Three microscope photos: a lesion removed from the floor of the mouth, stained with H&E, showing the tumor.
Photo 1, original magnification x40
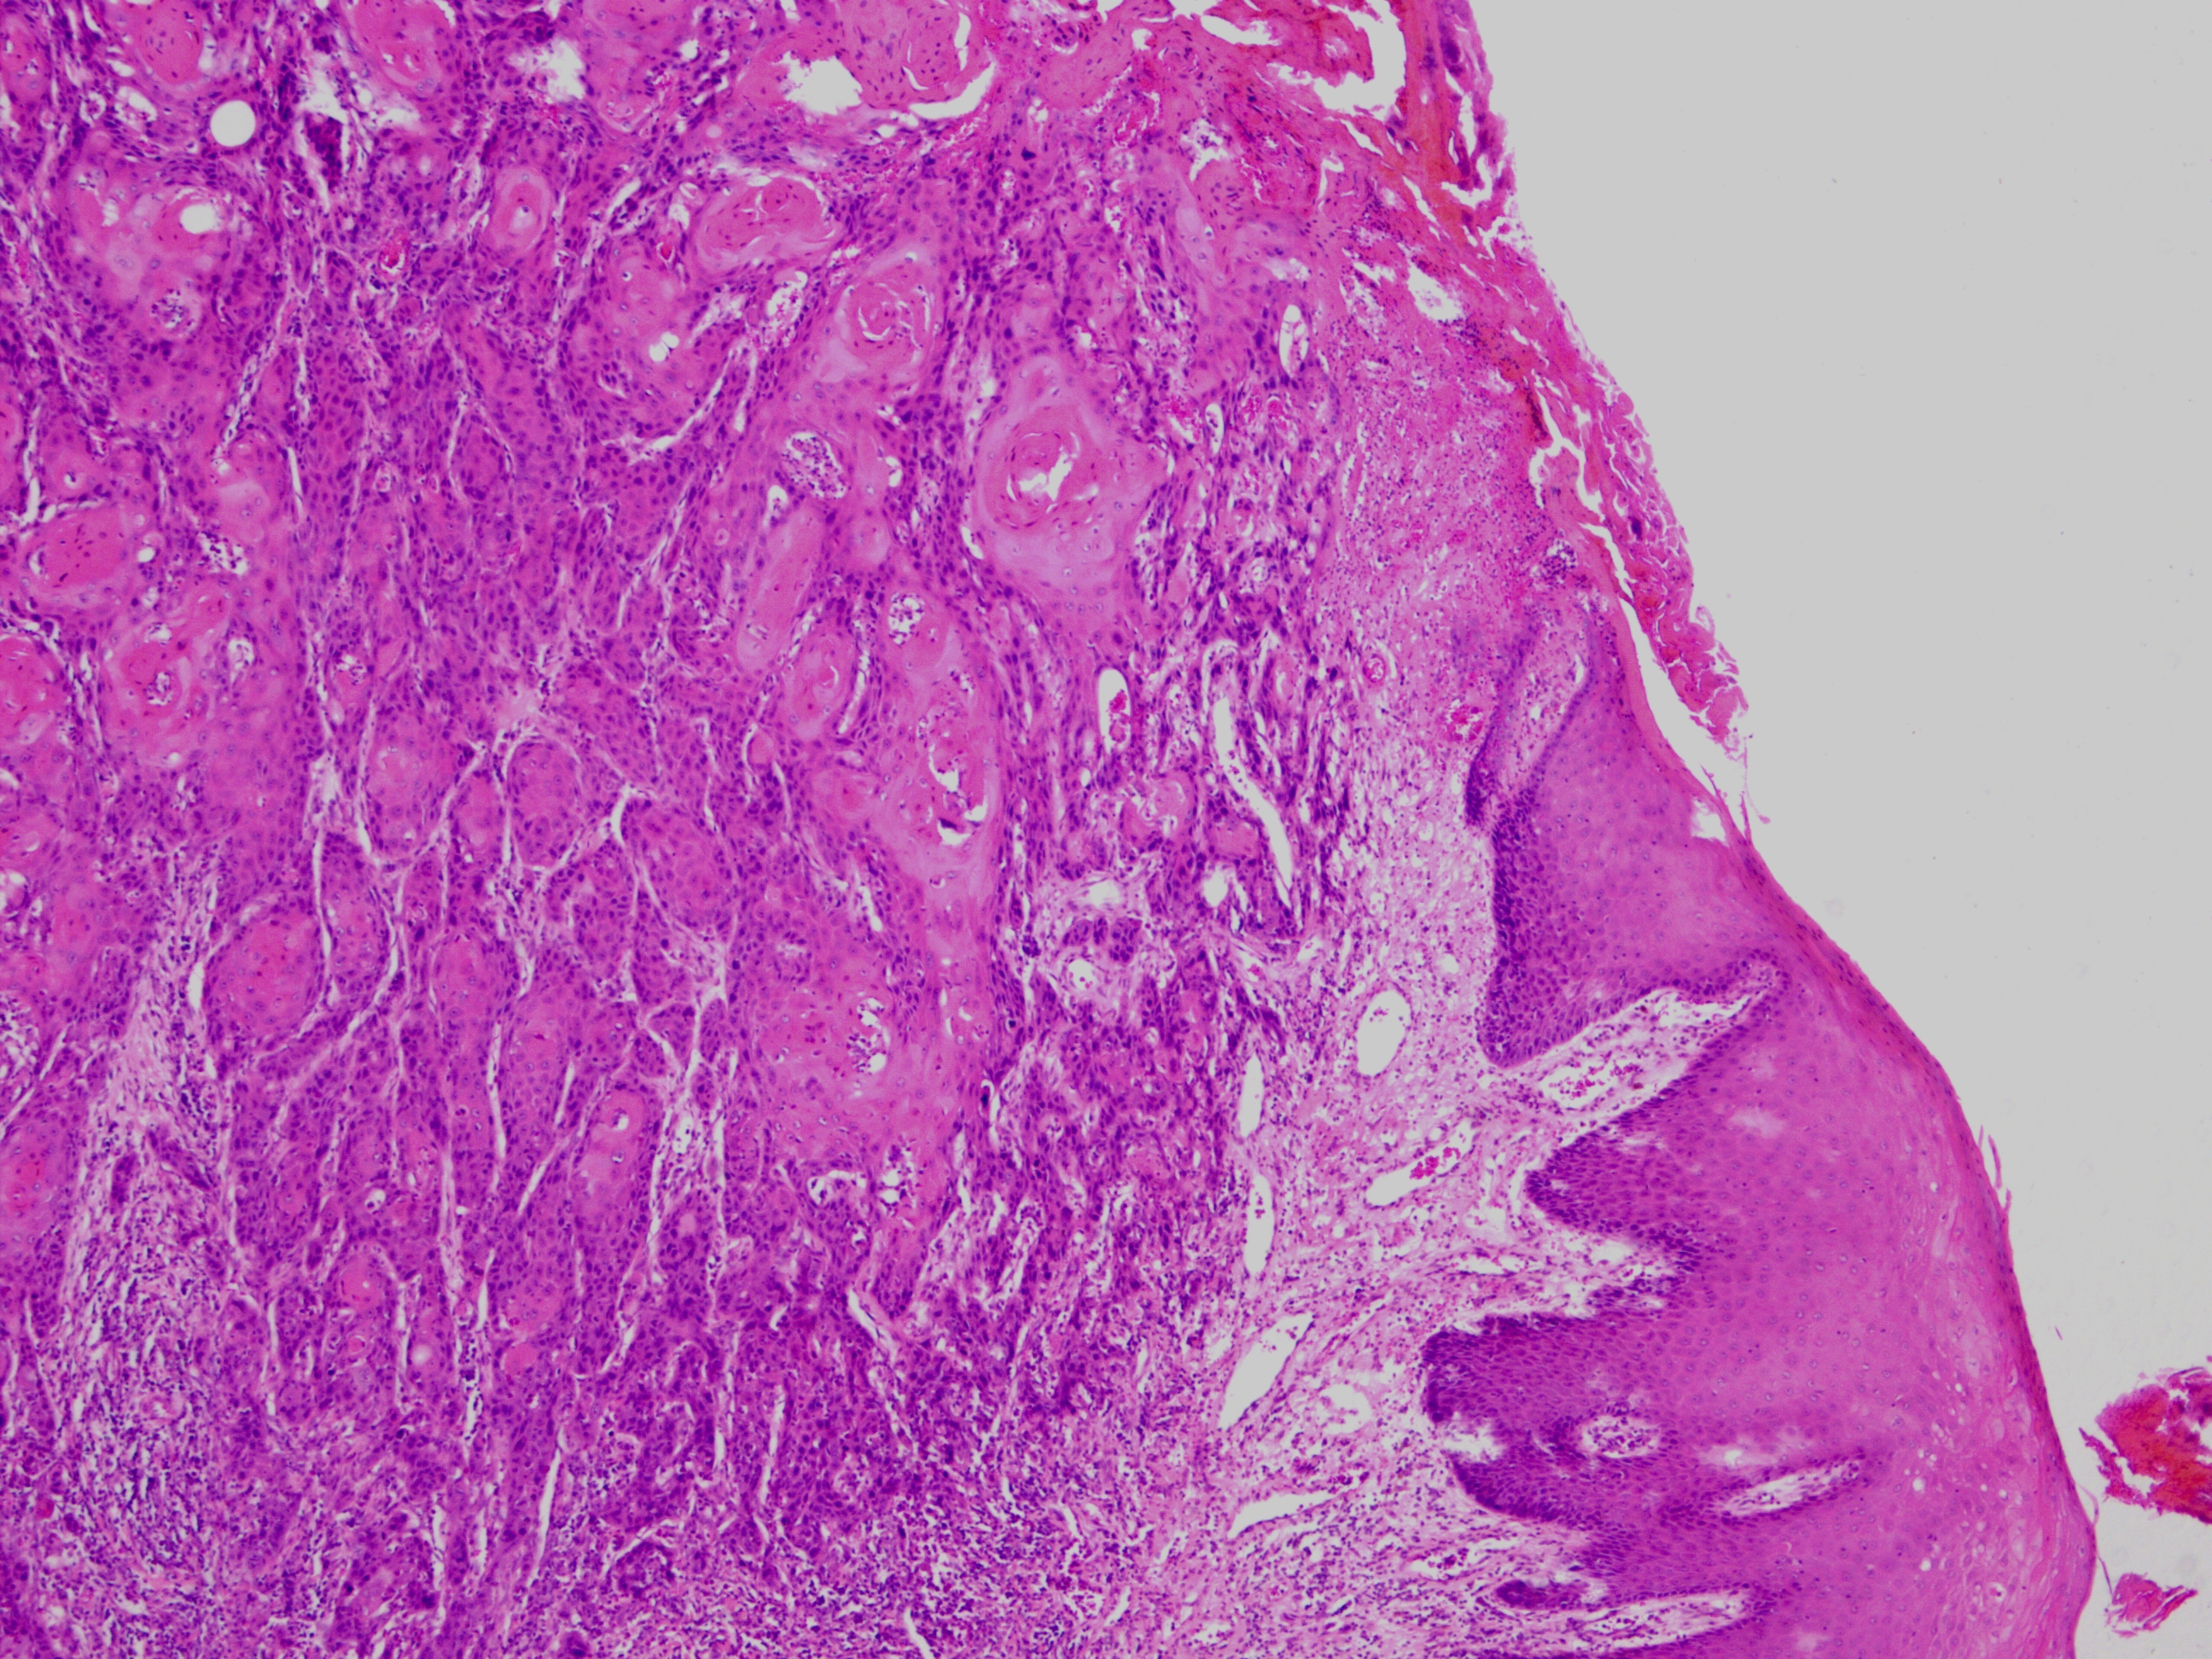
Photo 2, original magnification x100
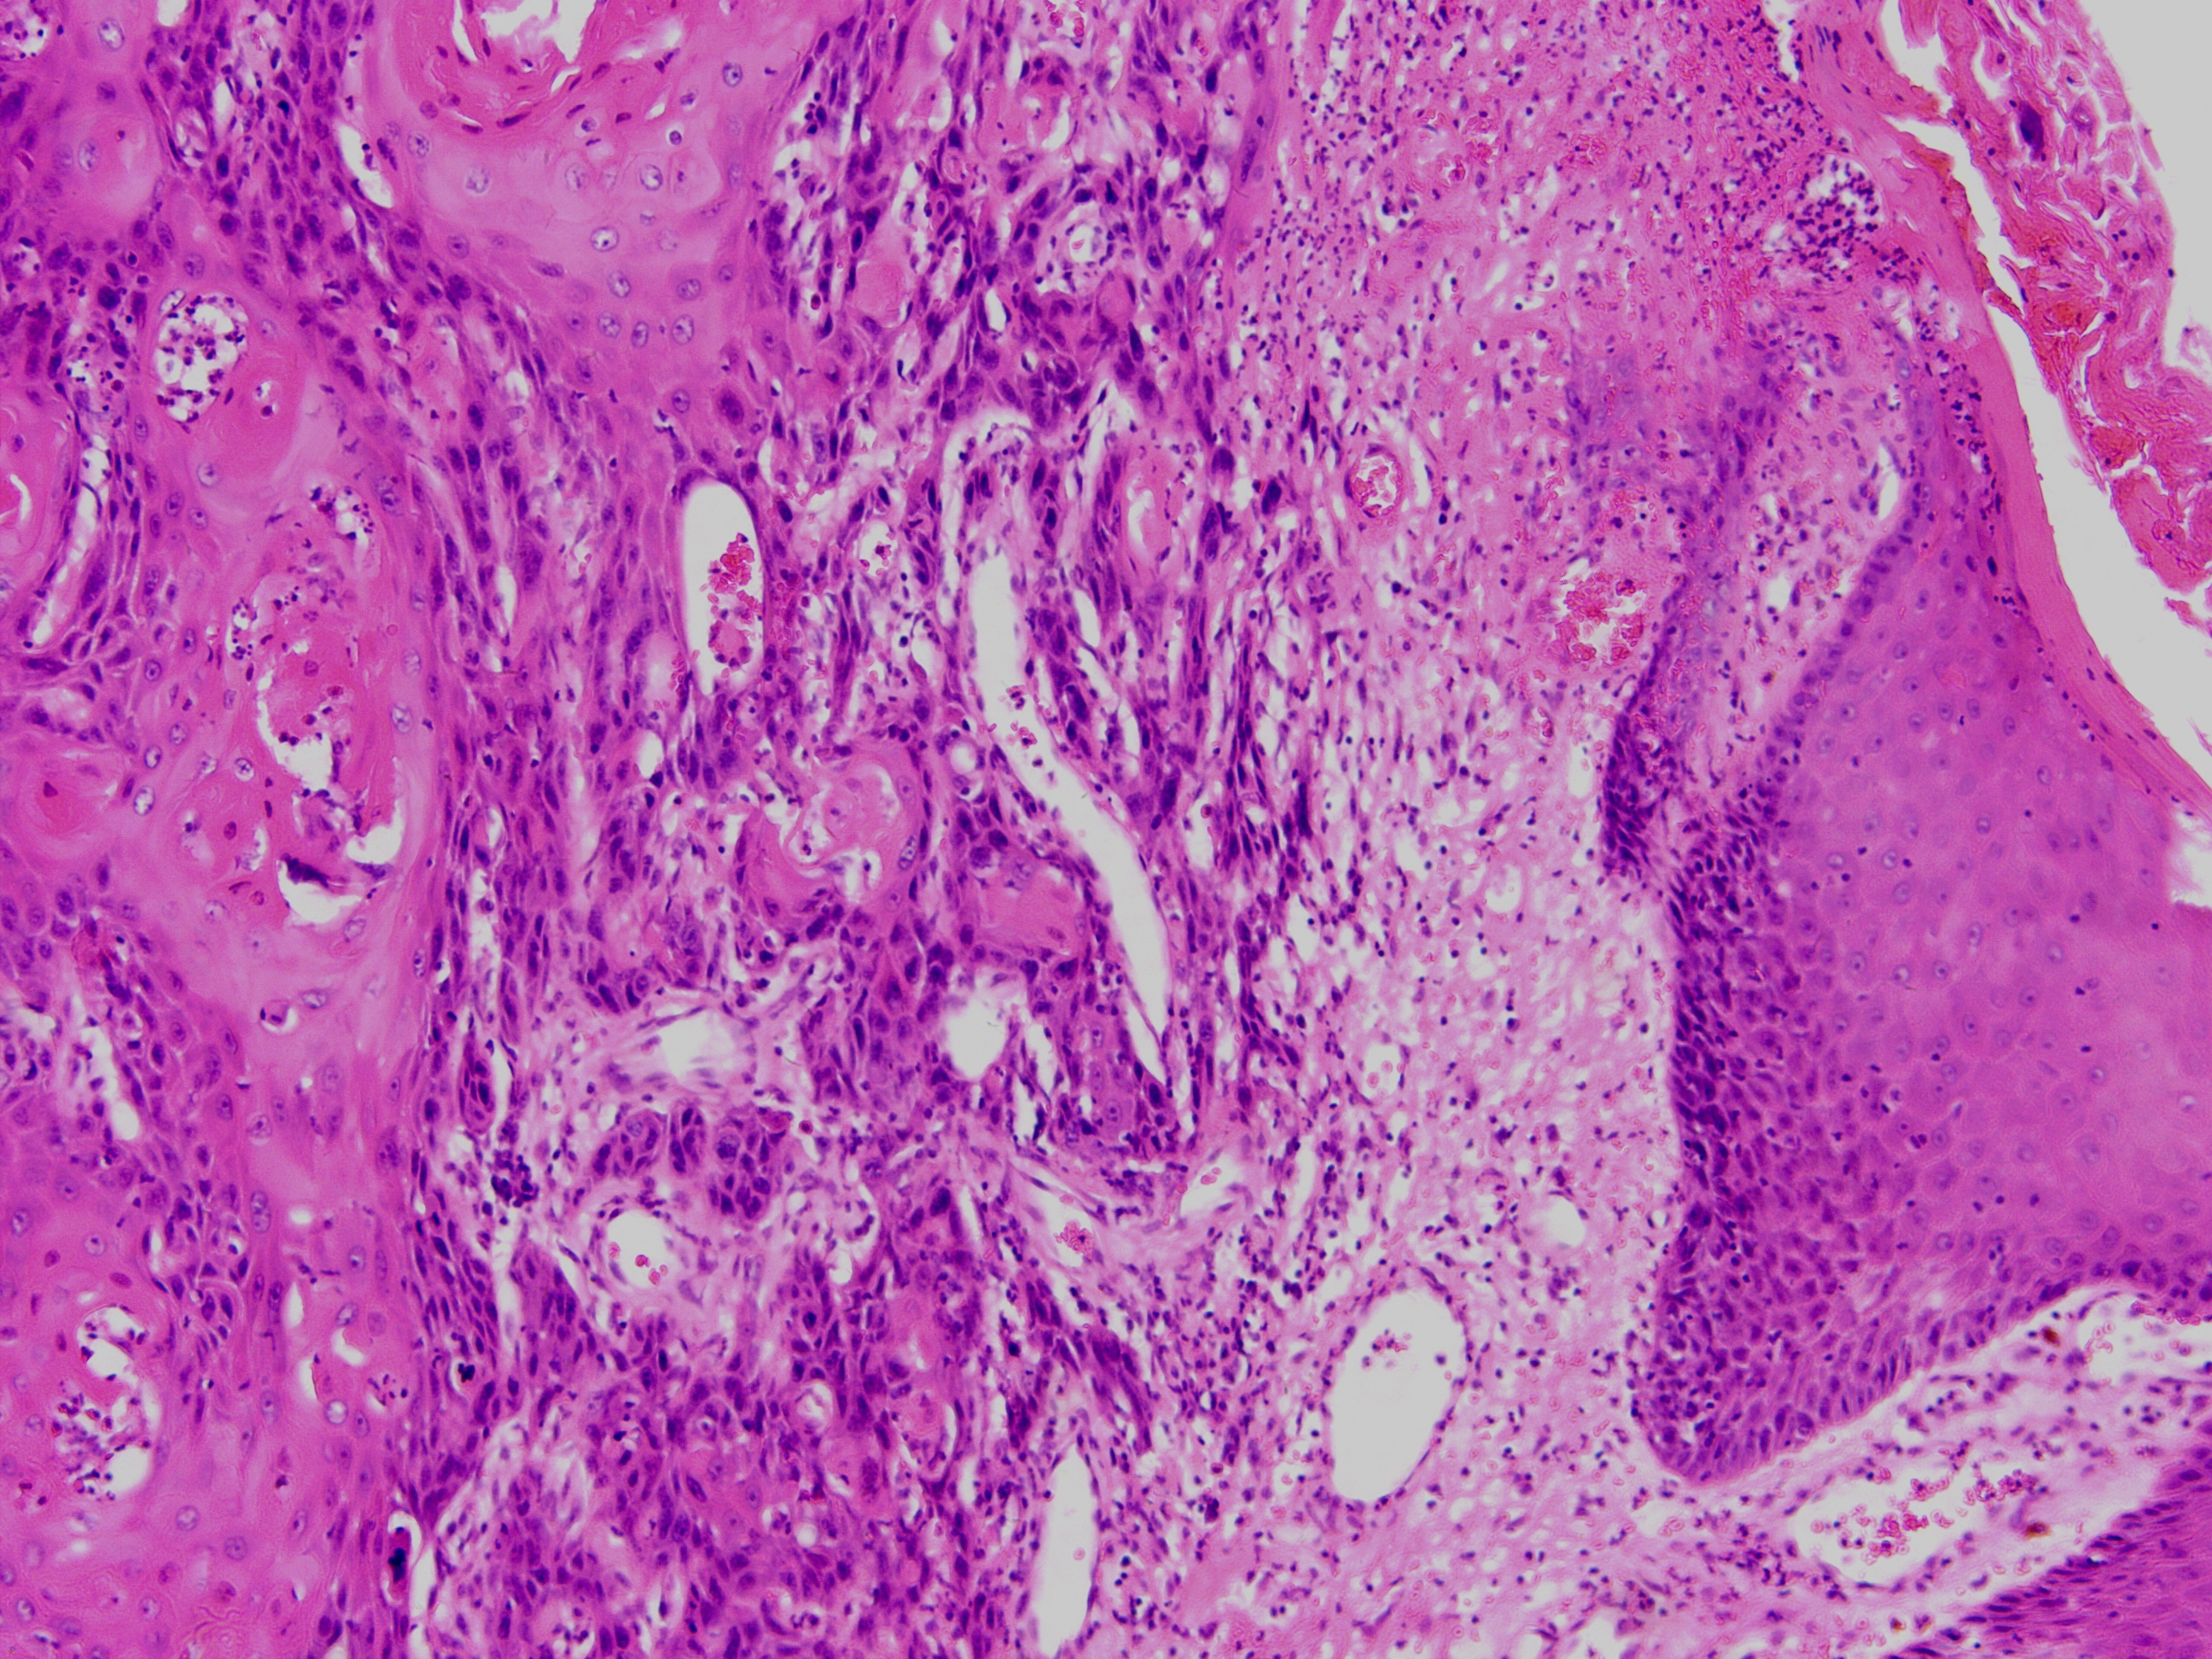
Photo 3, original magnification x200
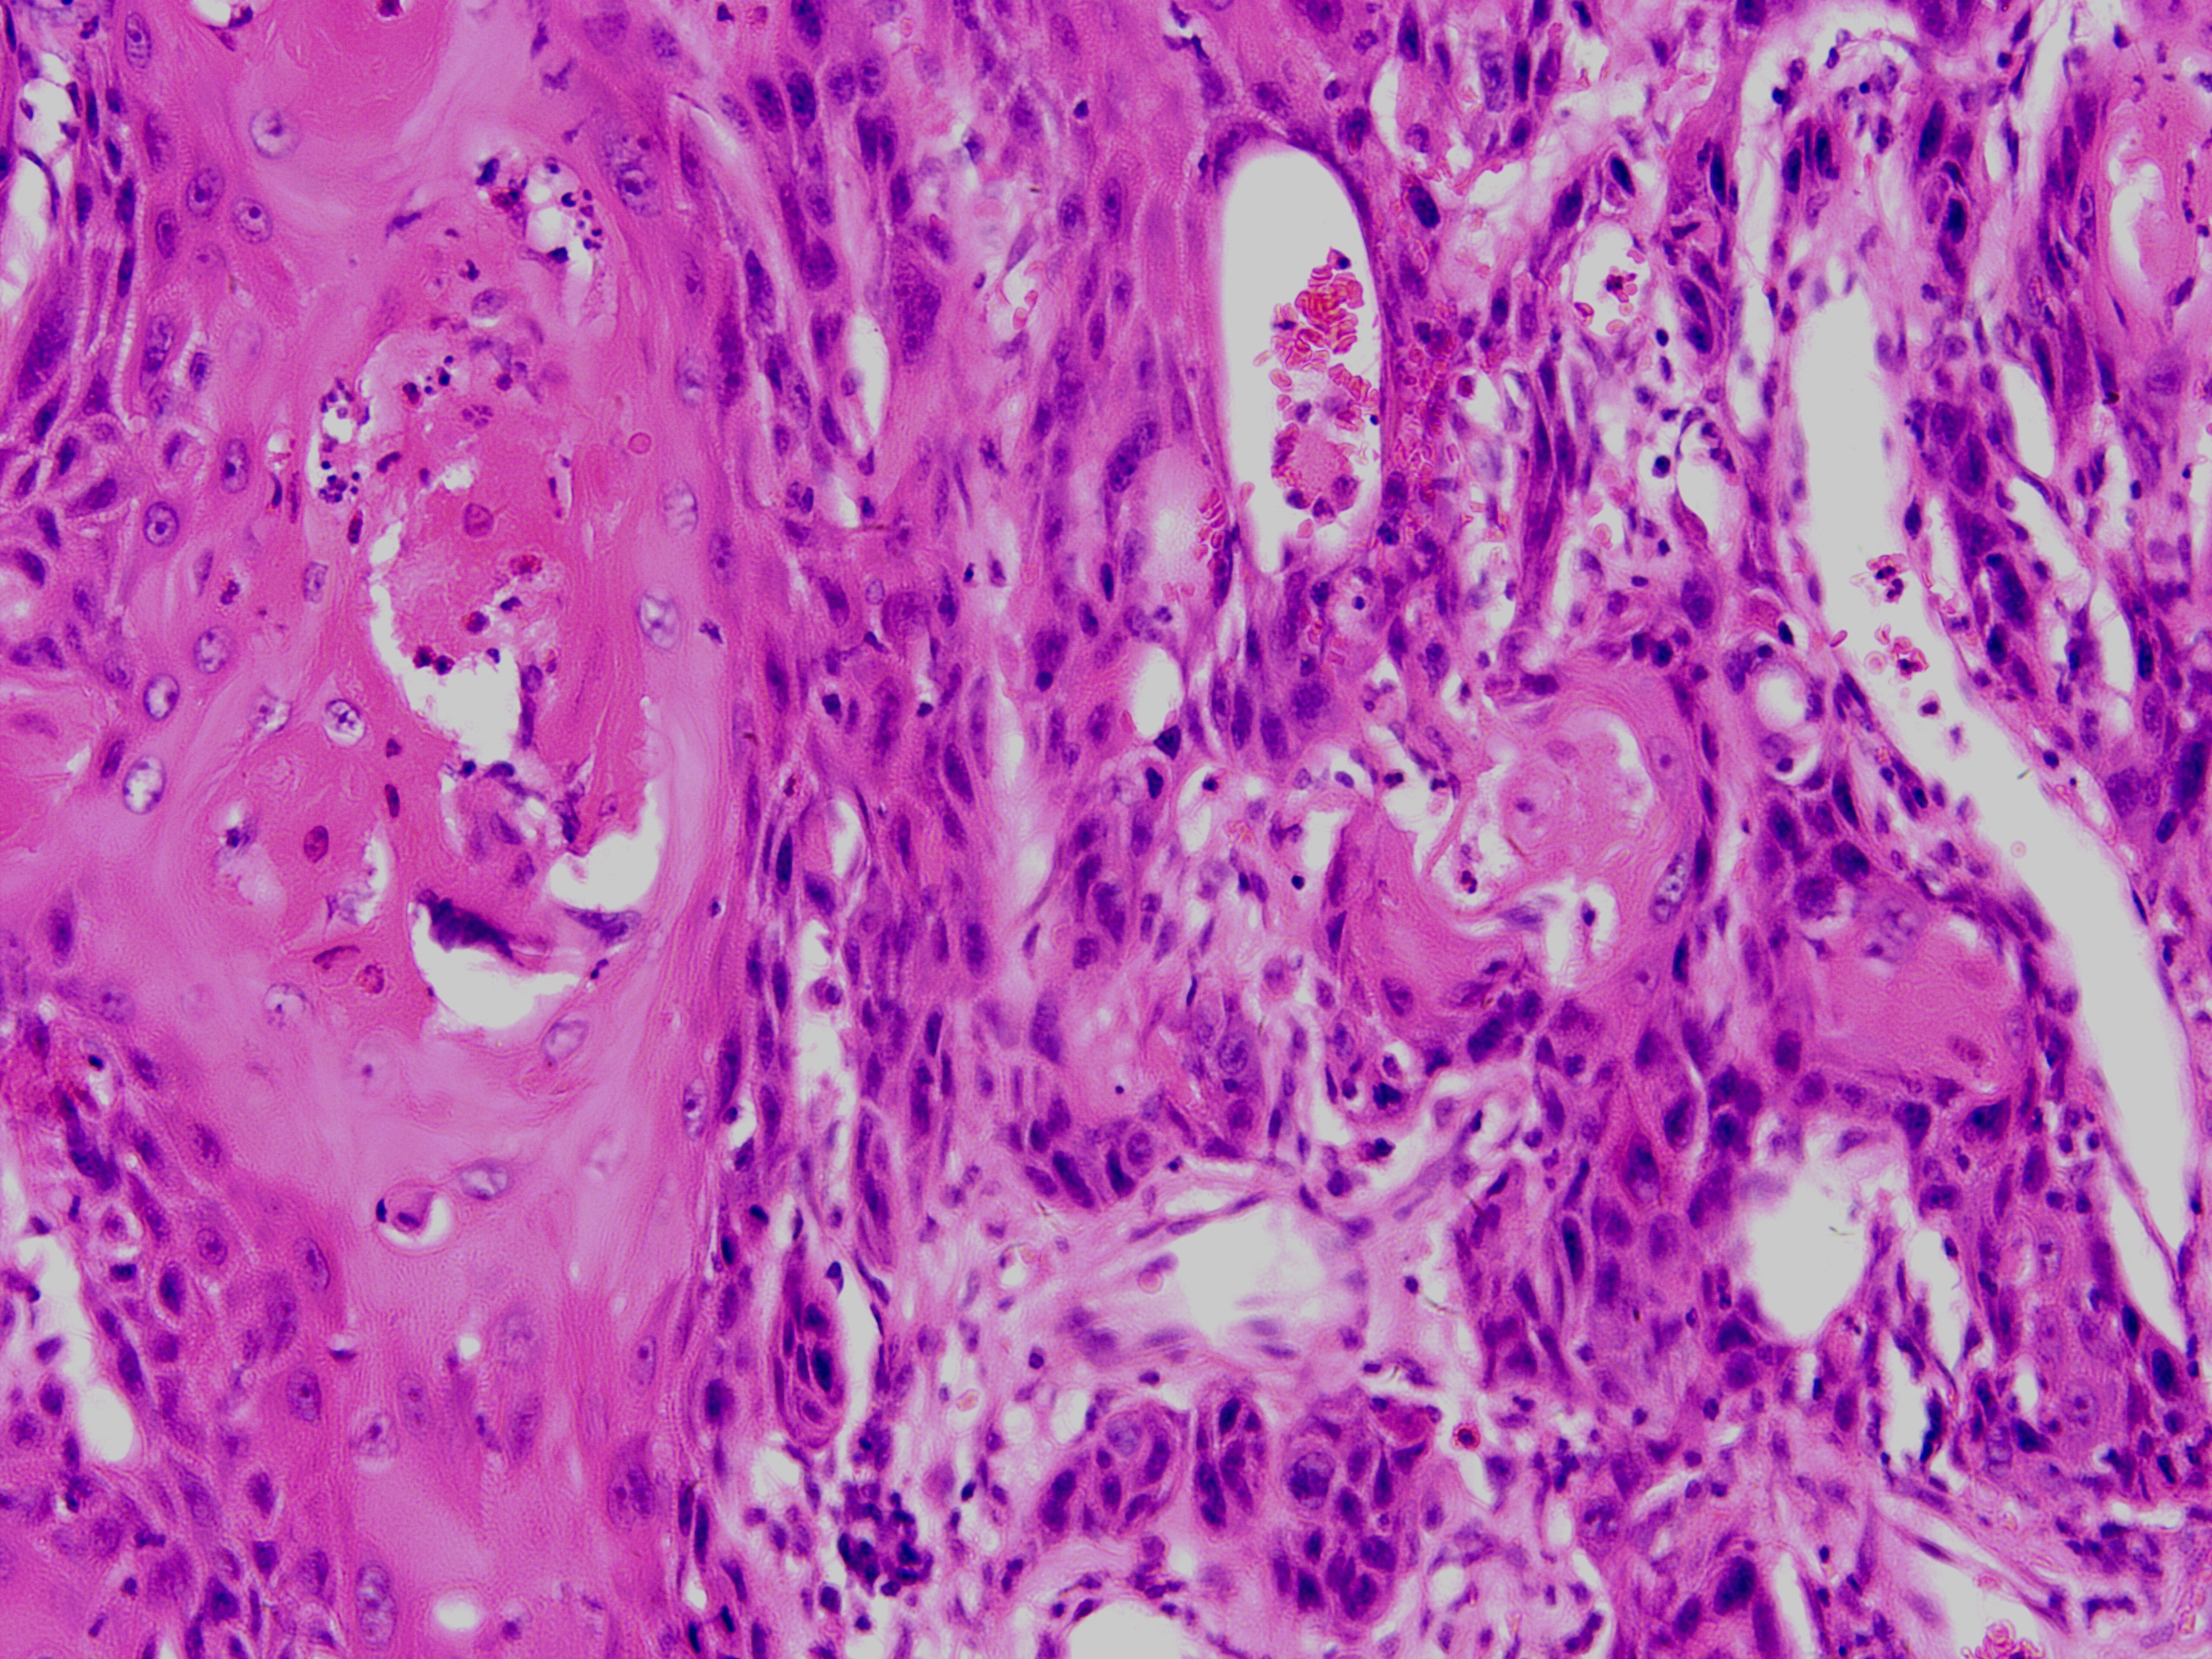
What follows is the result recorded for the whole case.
{
  "diagnosis": "oral squamous cell carcinoma",
  "differentiation": "moderately differentiated"
}